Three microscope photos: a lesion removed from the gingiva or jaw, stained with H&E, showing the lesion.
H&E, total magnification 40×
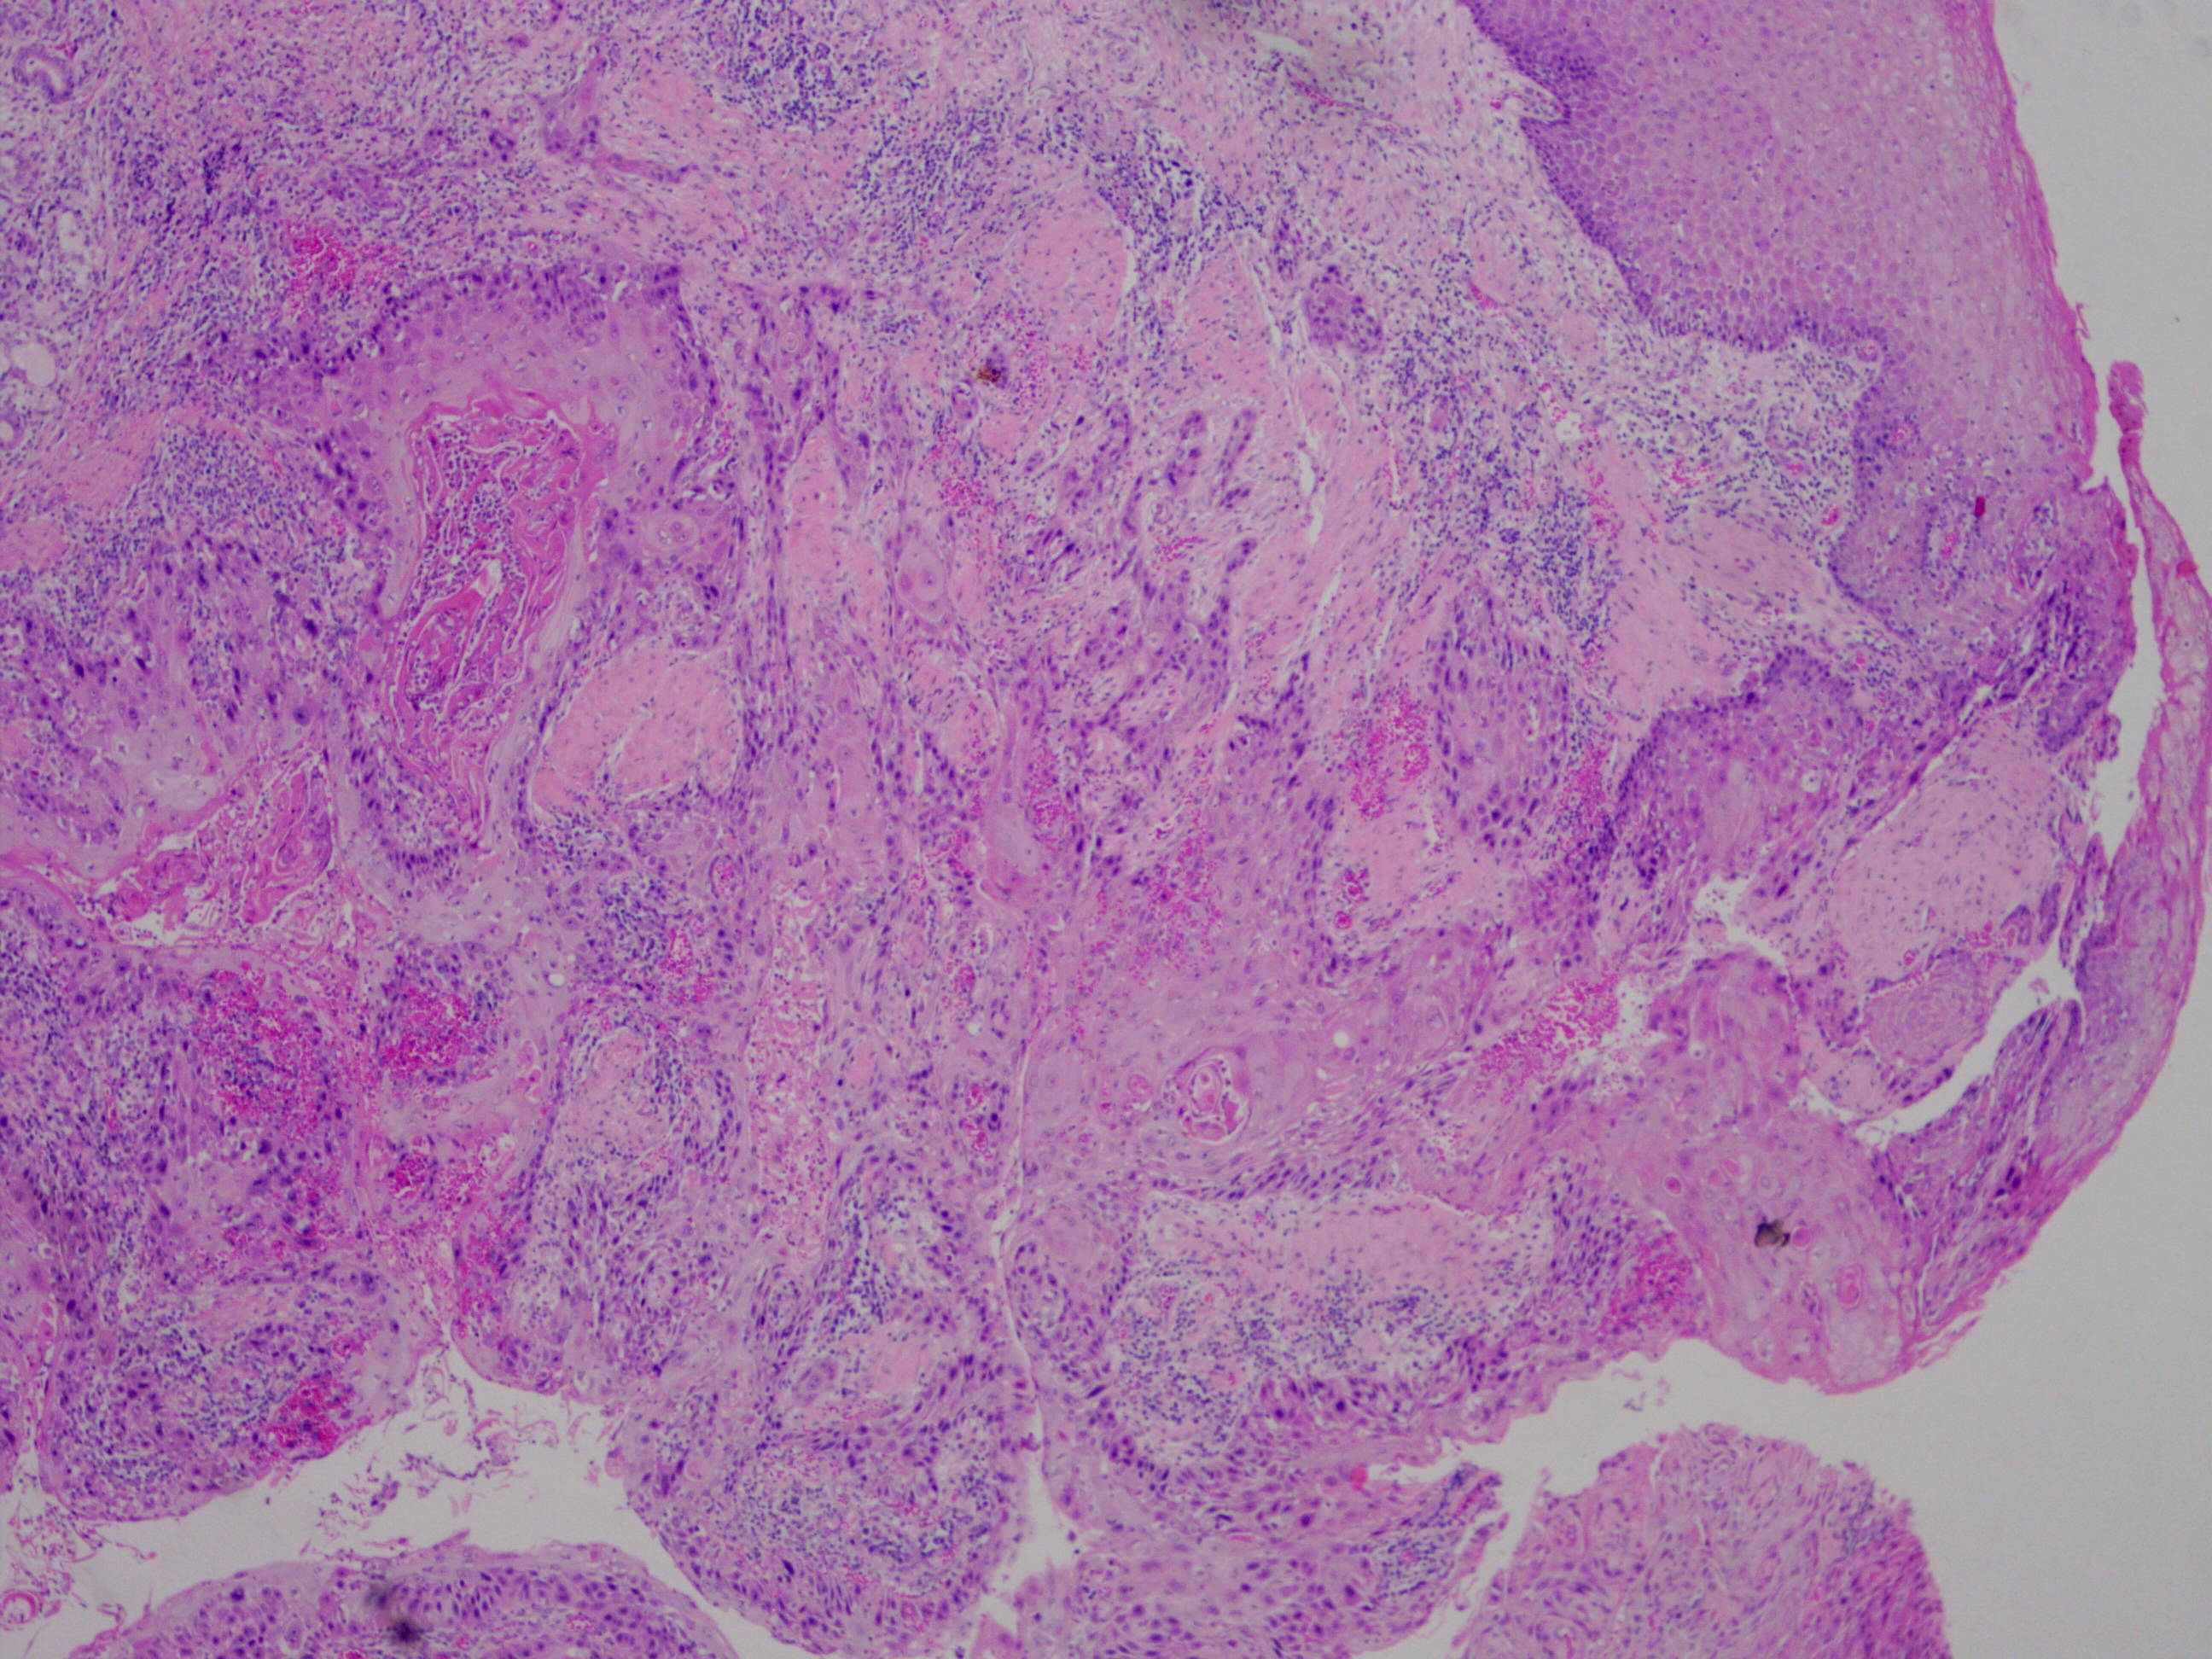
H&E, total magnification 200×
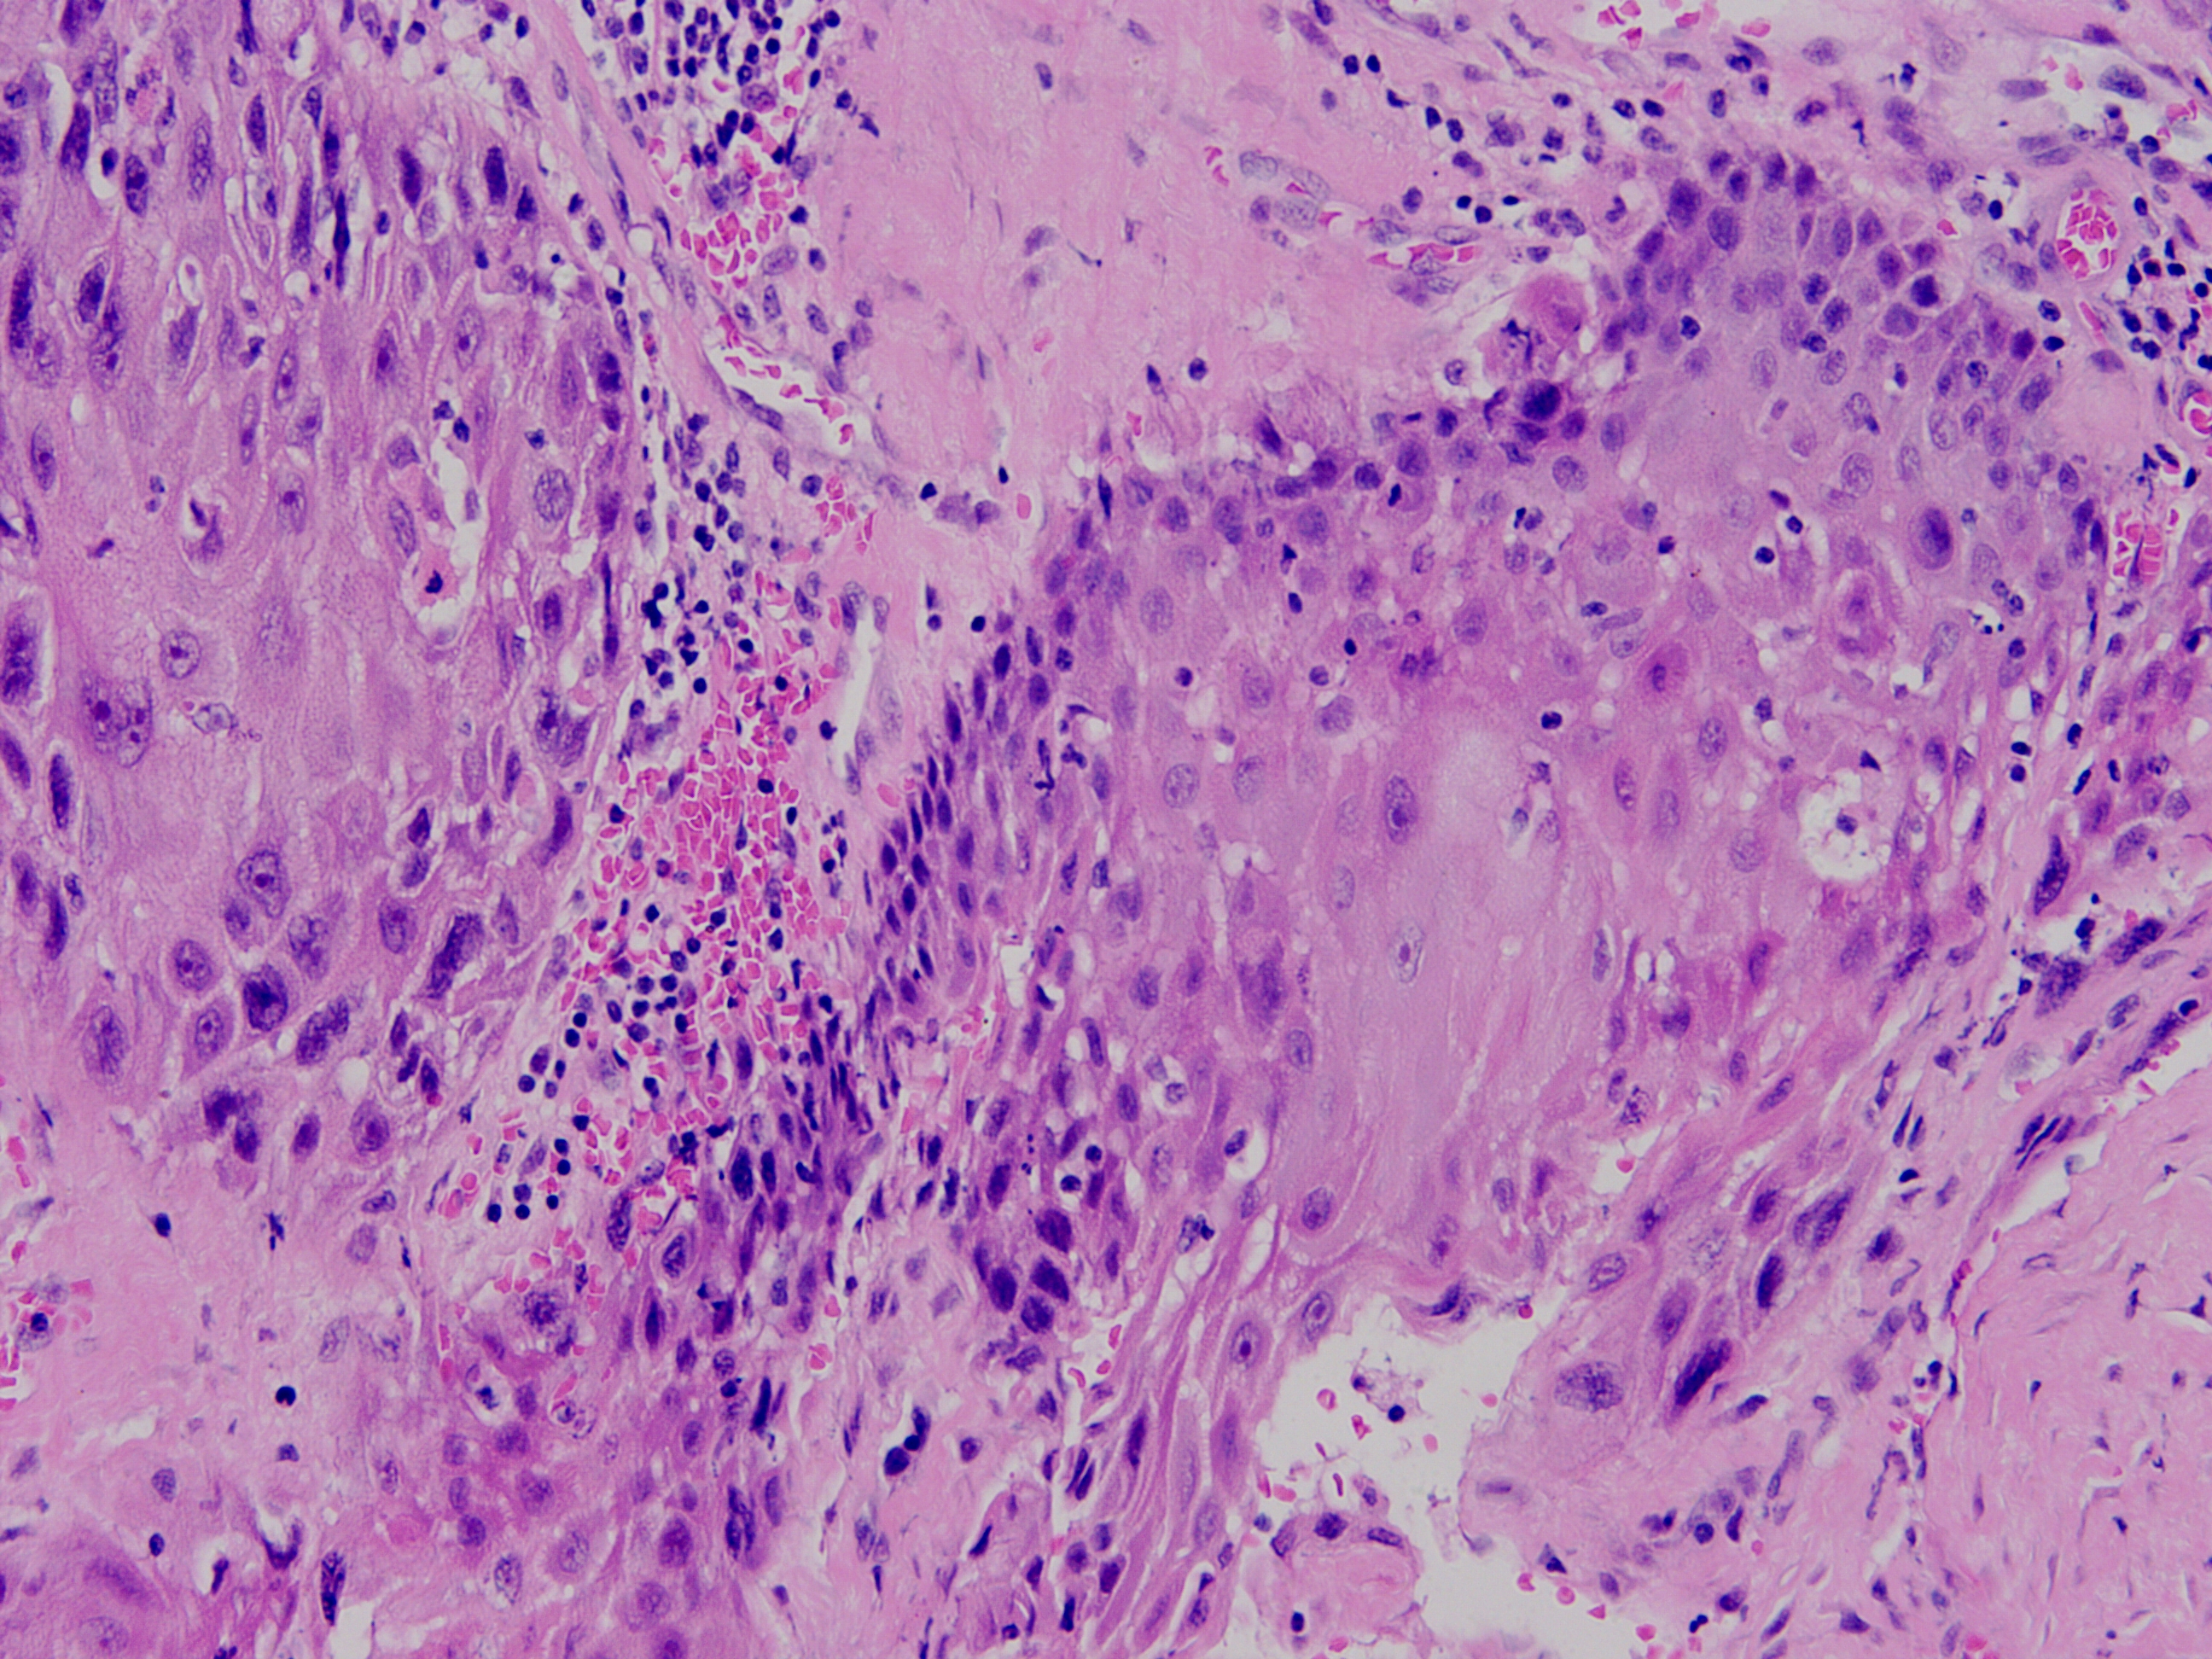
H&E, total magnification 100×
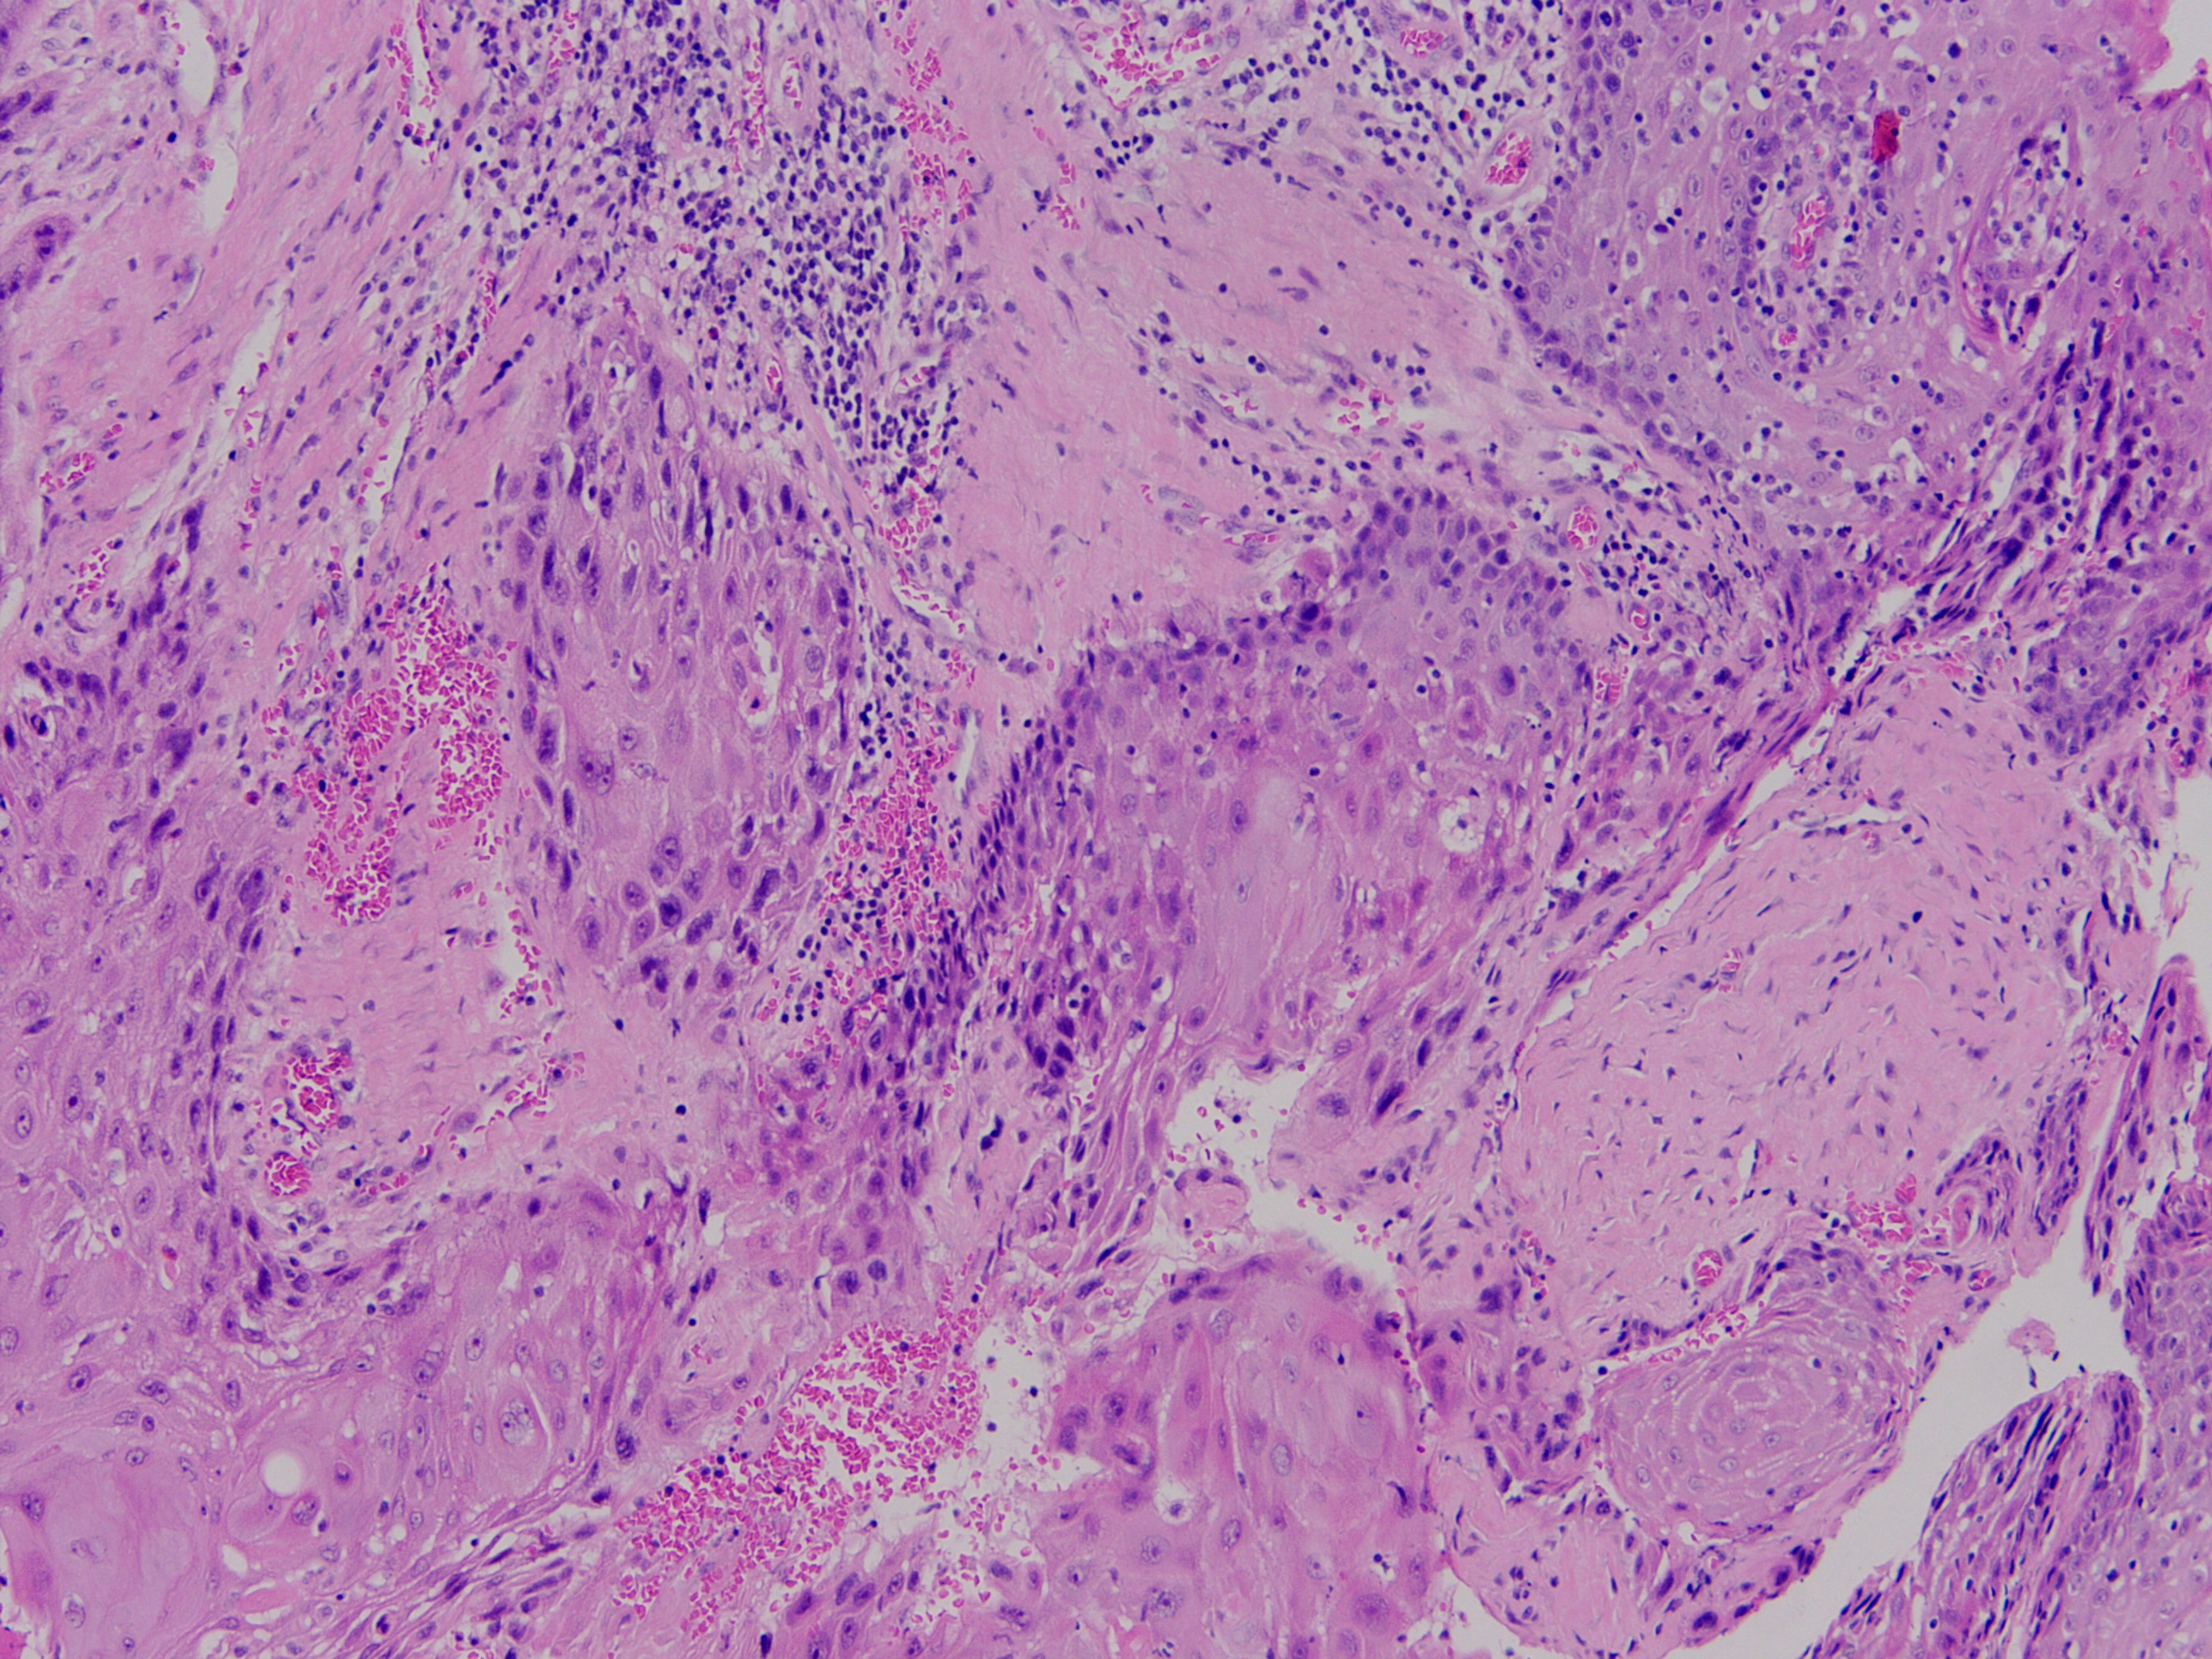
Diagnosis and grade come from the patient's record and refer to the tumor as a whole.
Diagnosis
Squamous cell carcinoma, moderately differentiated.